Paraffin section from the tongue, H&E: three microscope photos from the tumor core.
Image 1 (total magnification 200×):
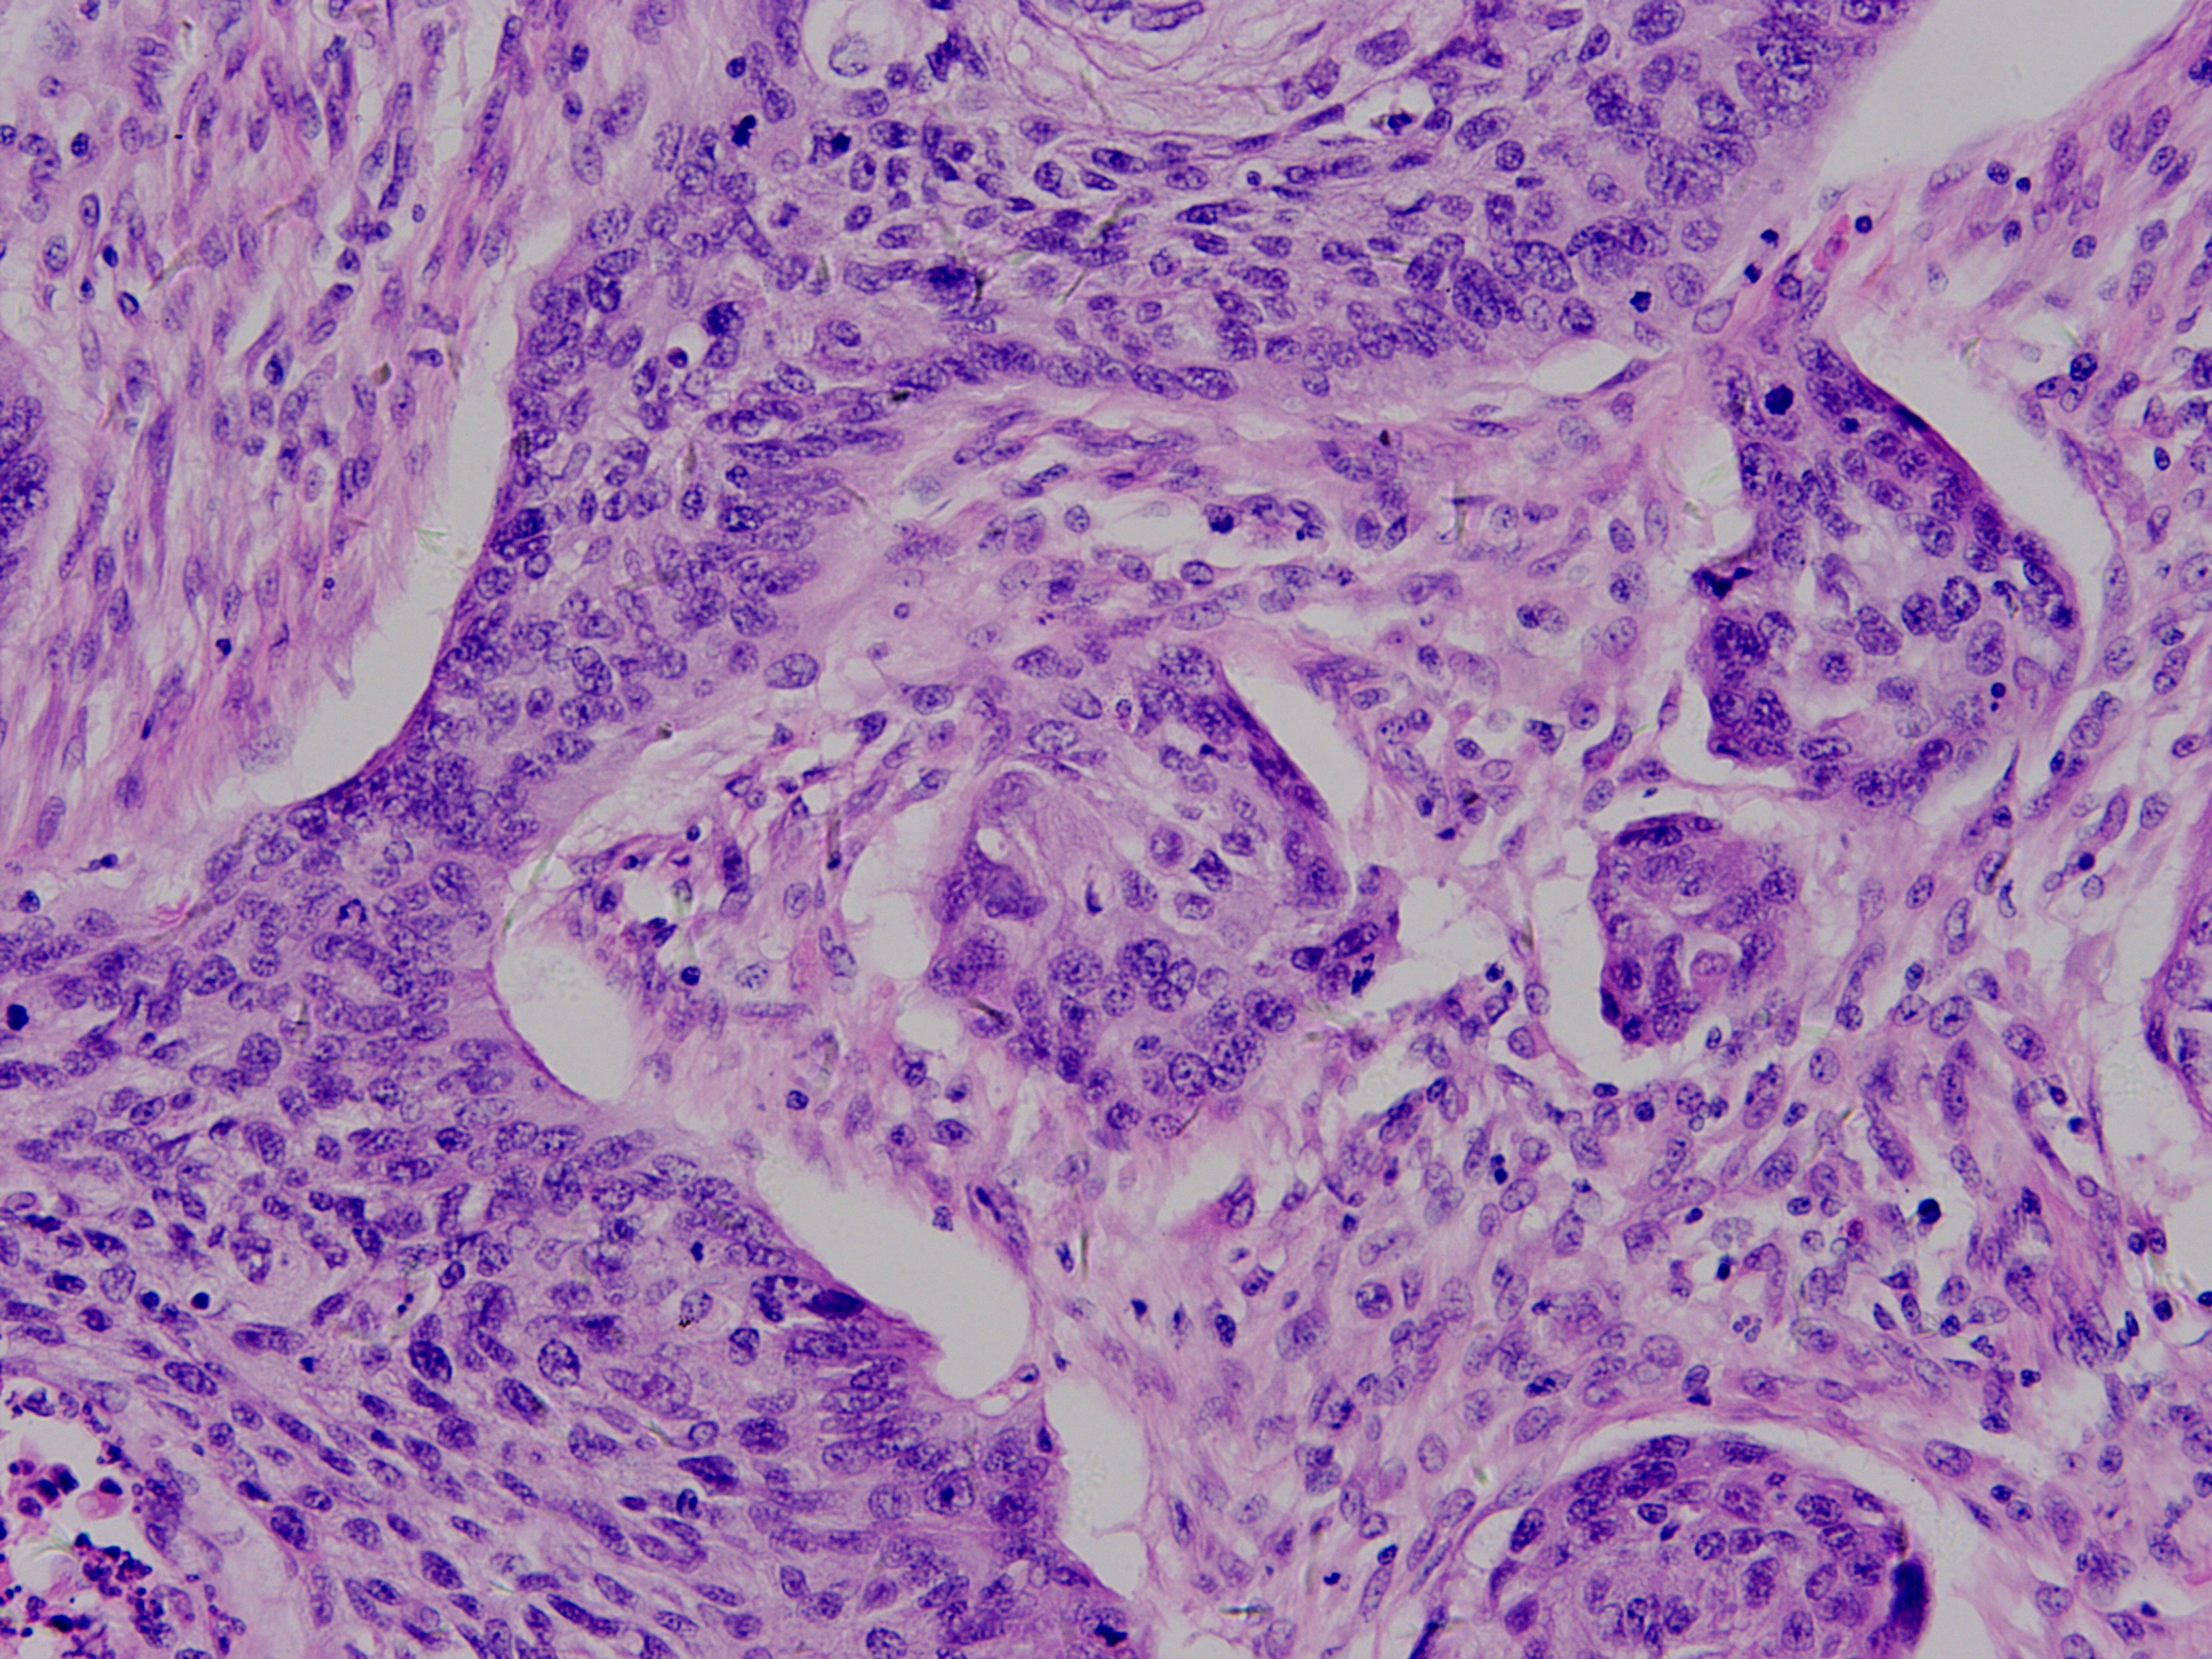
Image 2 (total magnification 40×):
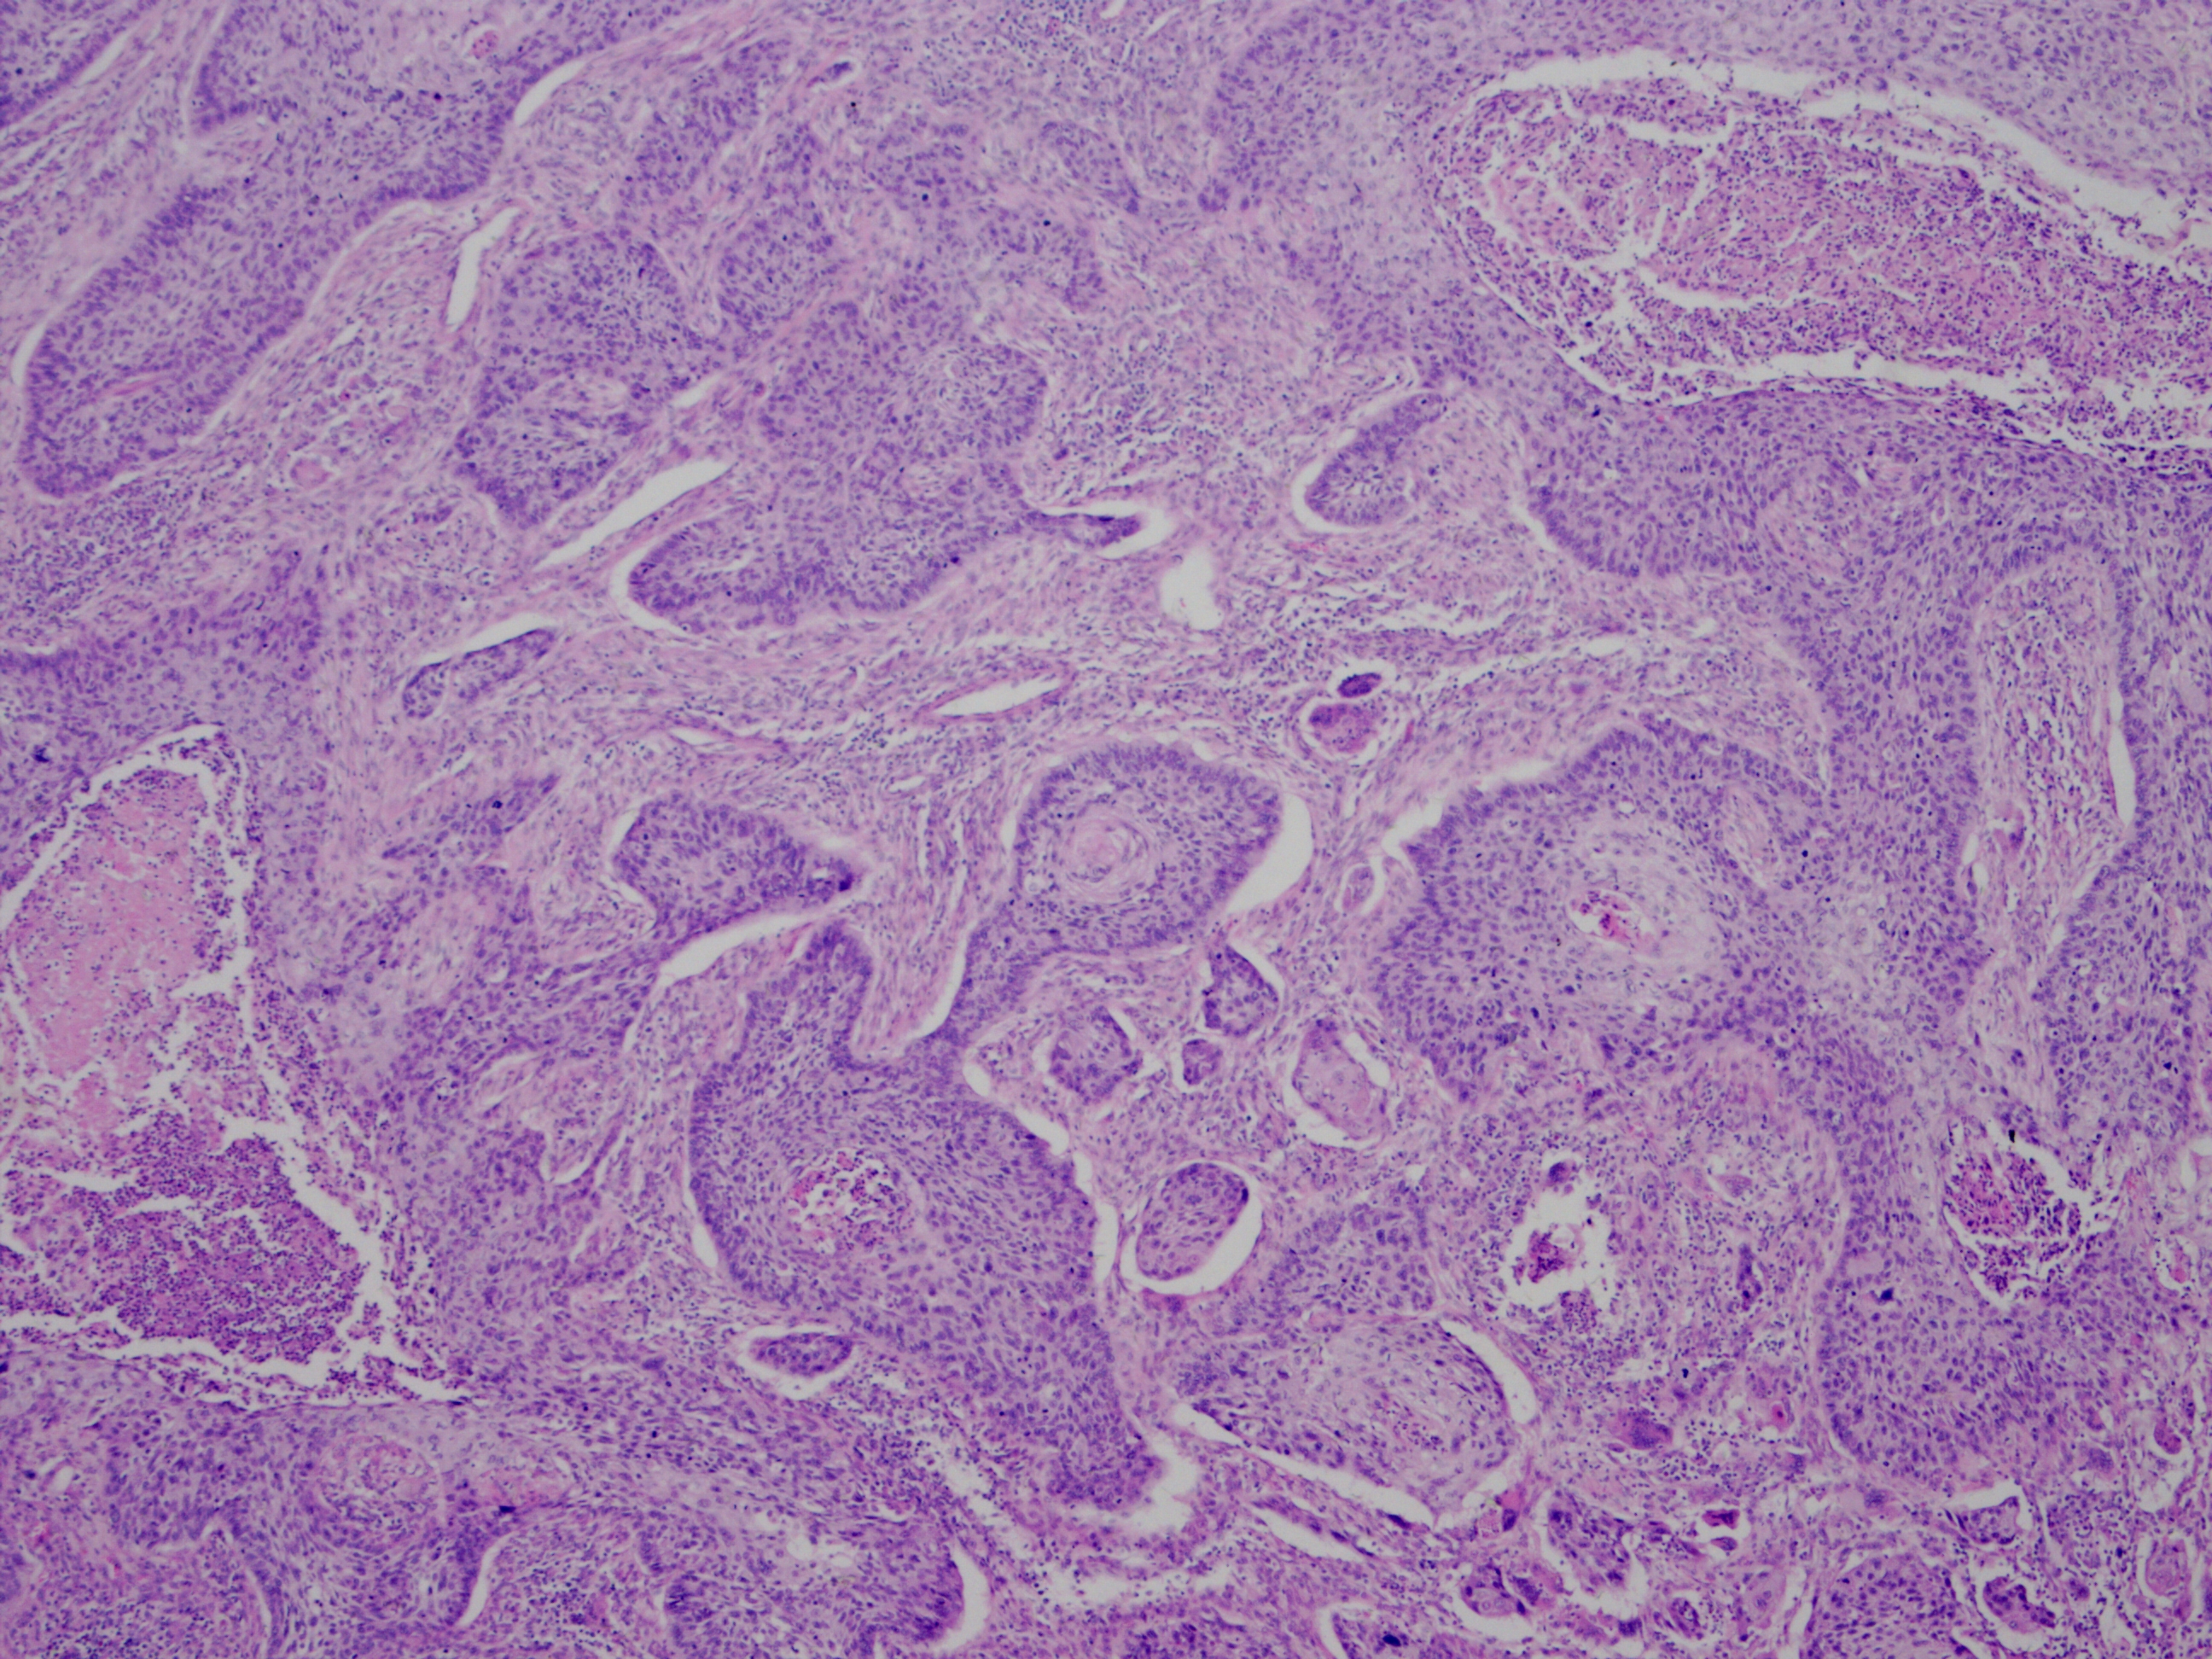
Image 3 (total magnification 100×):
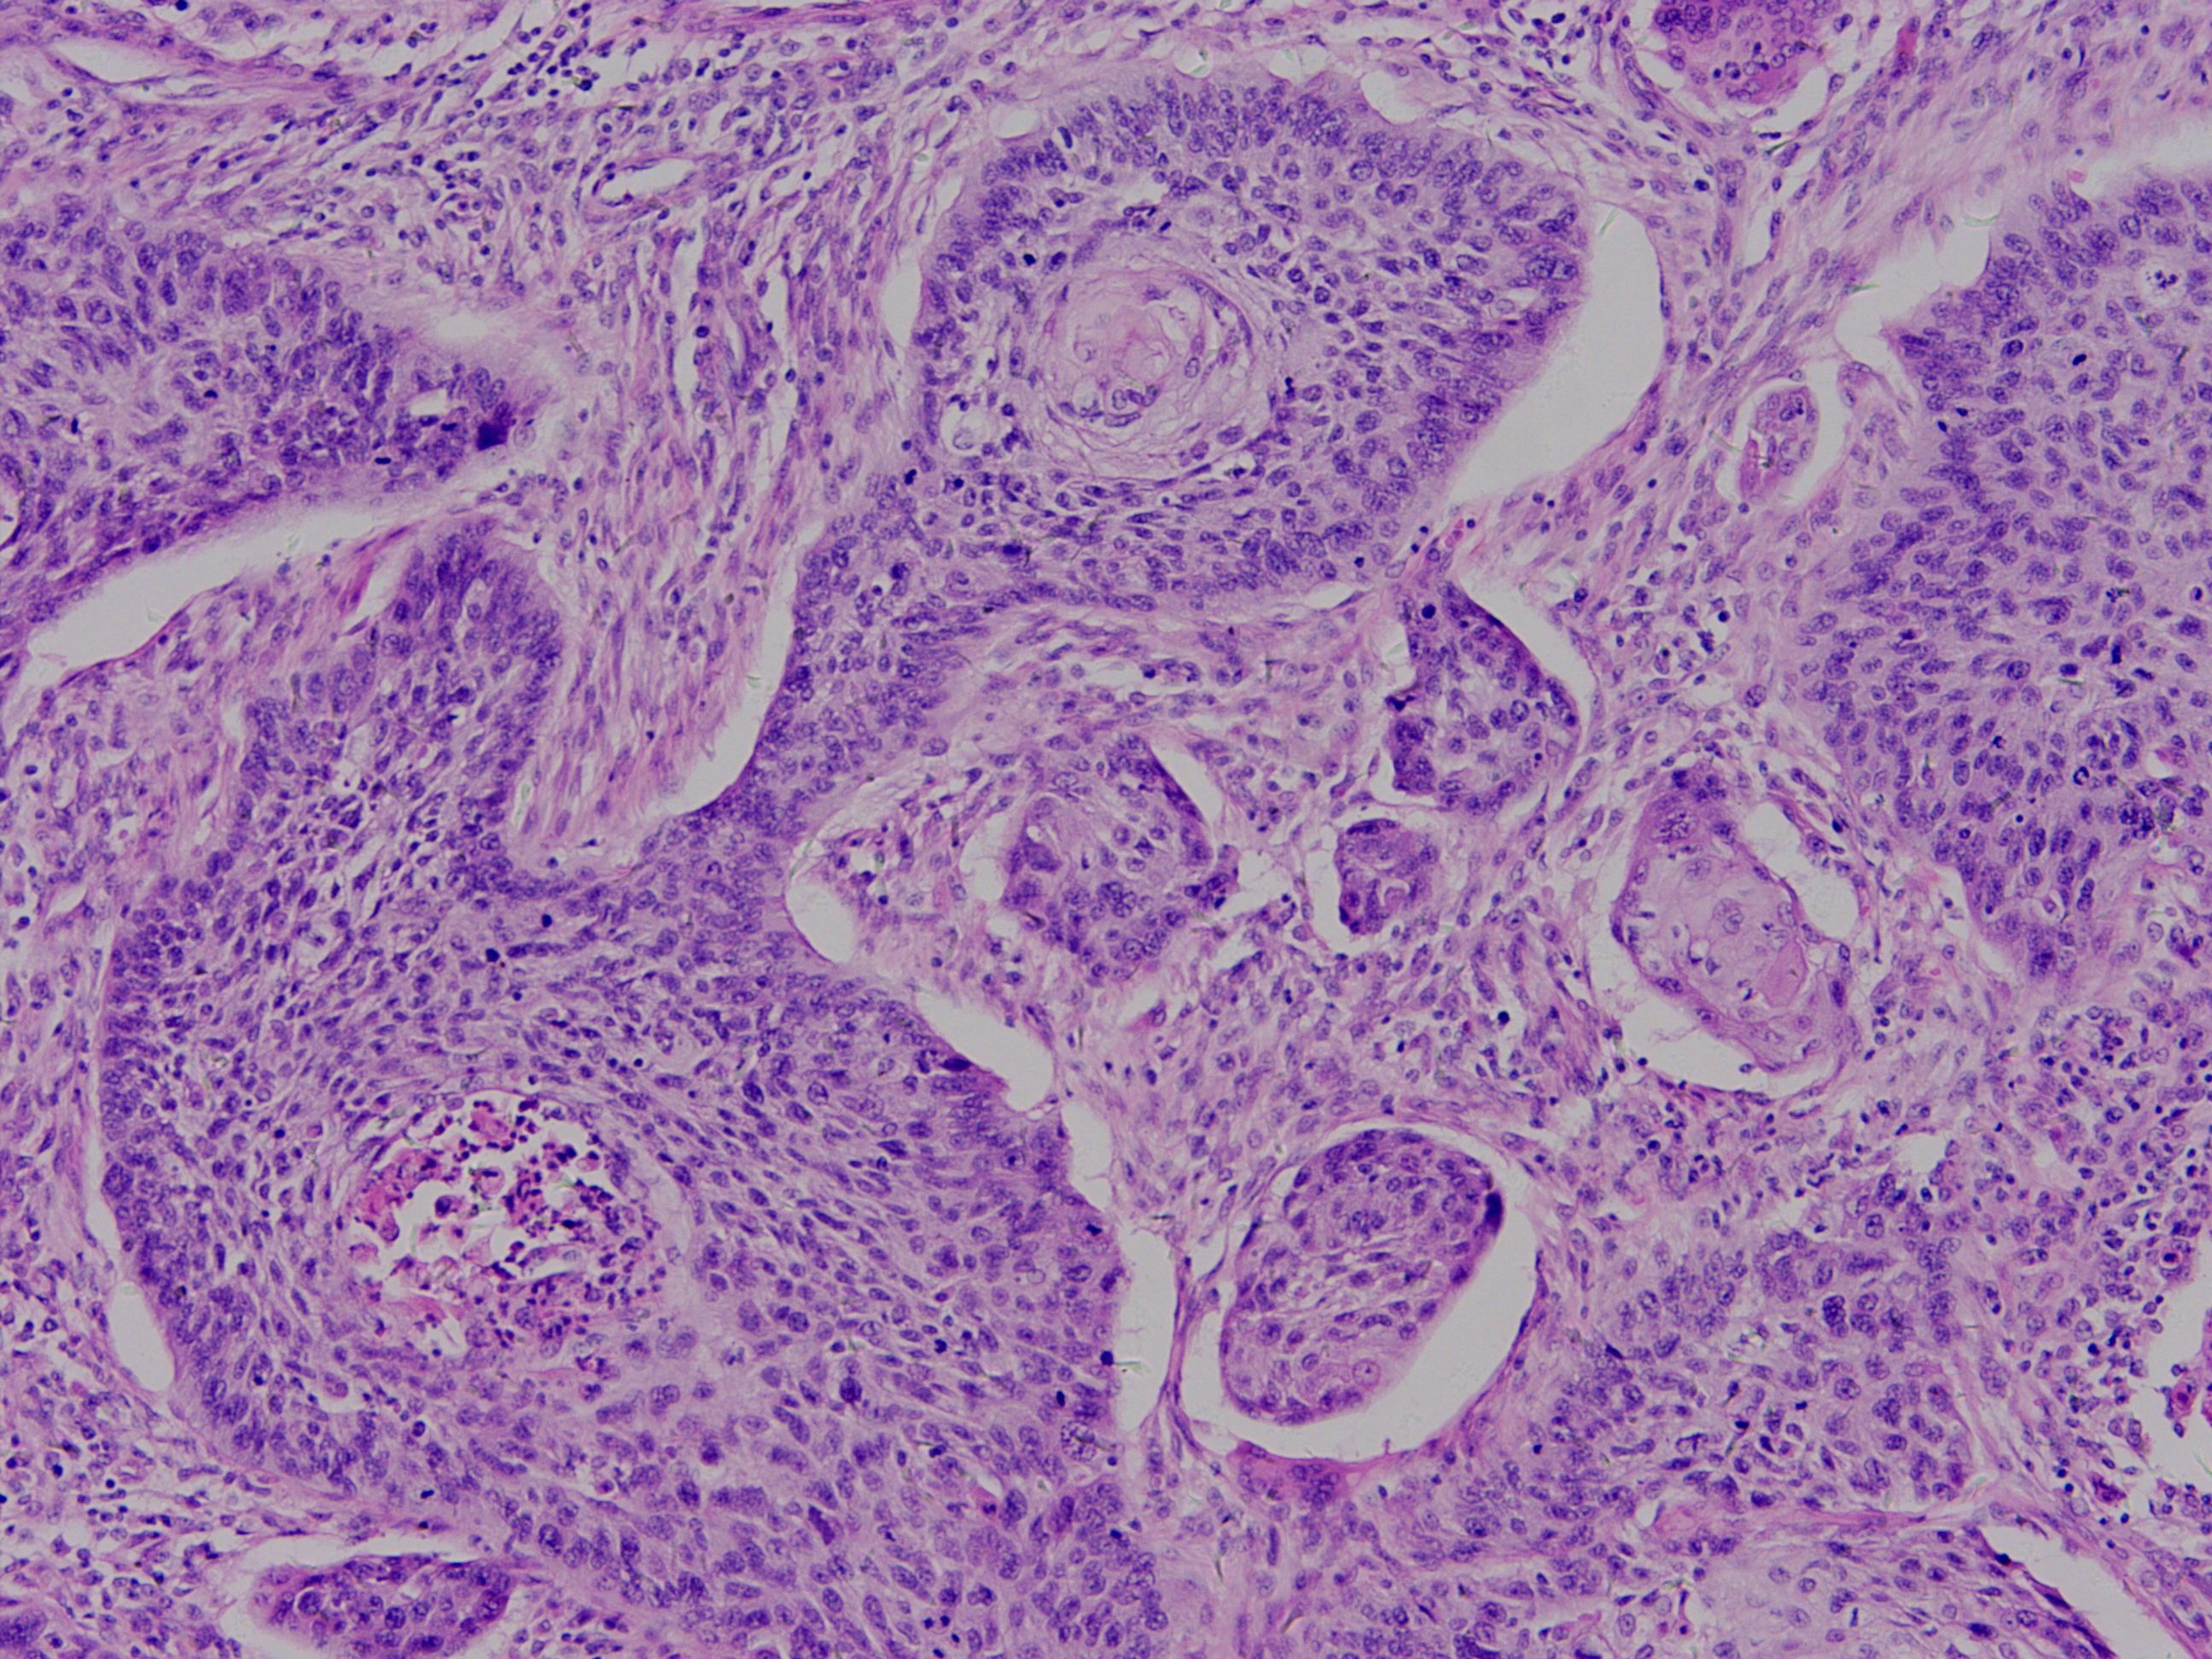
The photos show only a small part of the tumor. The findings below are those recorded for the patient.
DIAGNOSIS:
Moderately differentiated squamous cell carcinoma (G2).
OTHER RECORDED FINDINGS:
The record shows no intravascular tumor emboli, perineural invasion or lymph node metastasis. The record gives the surgical margin as clear of tumor.